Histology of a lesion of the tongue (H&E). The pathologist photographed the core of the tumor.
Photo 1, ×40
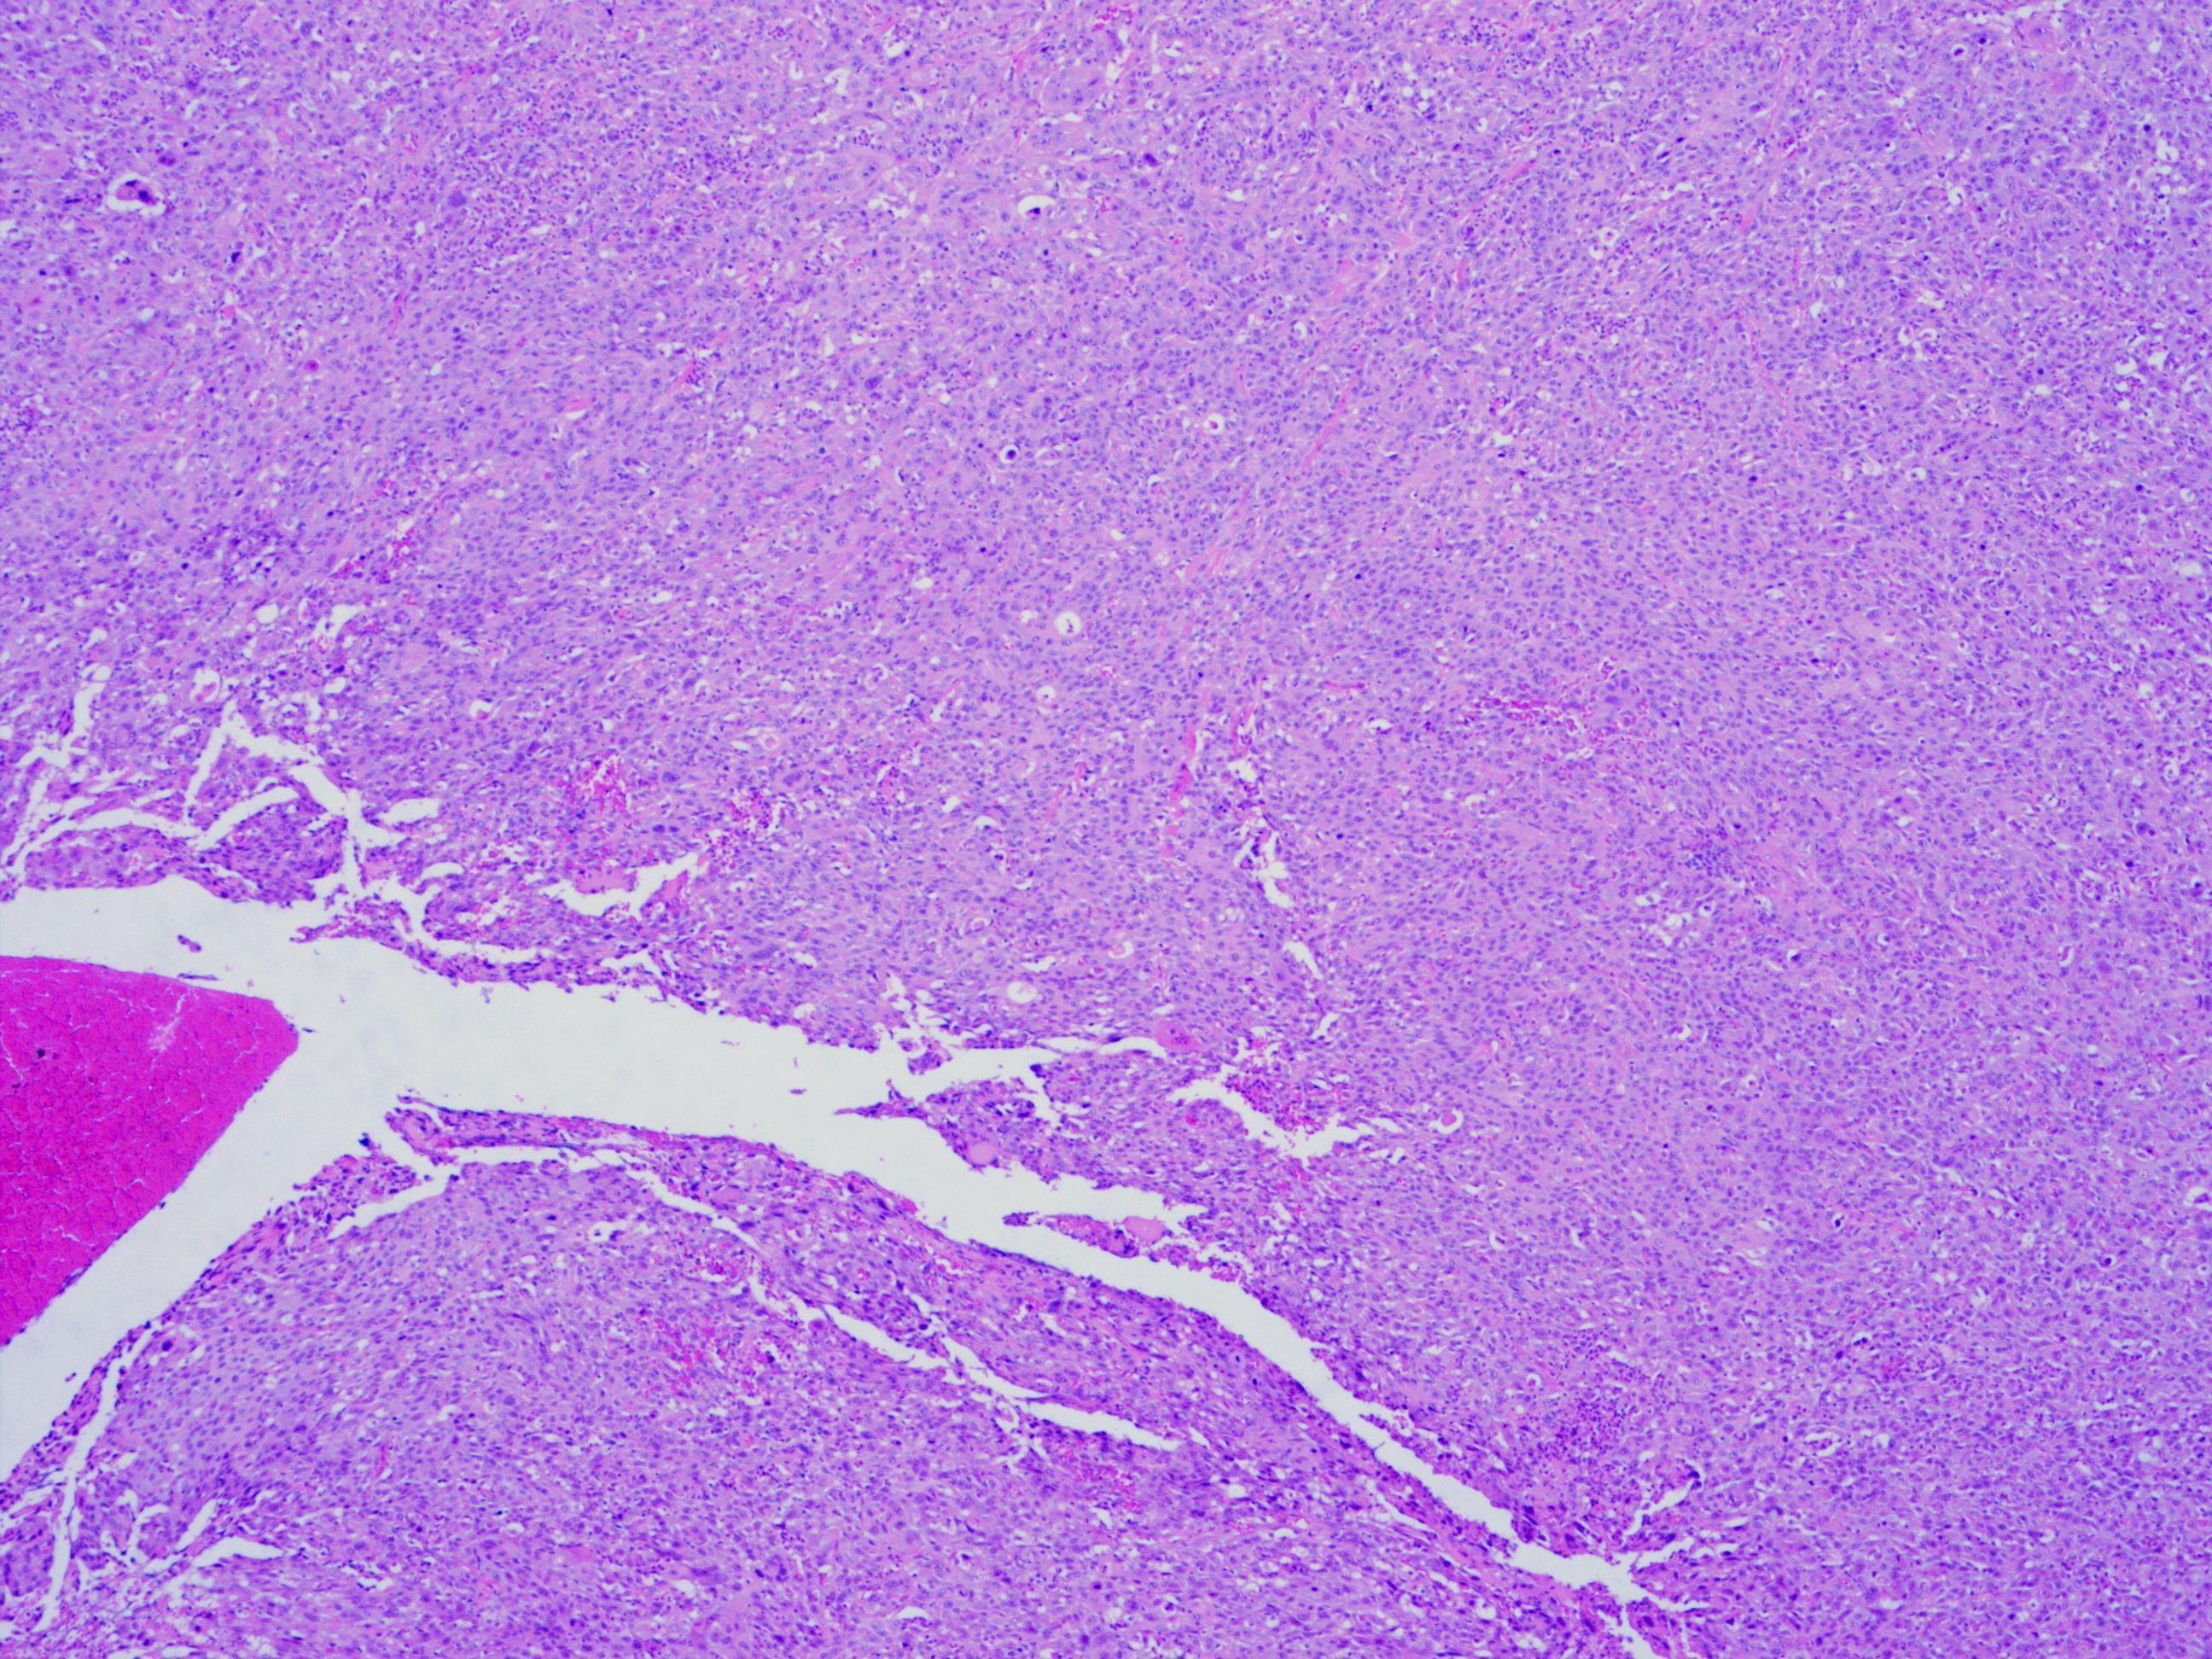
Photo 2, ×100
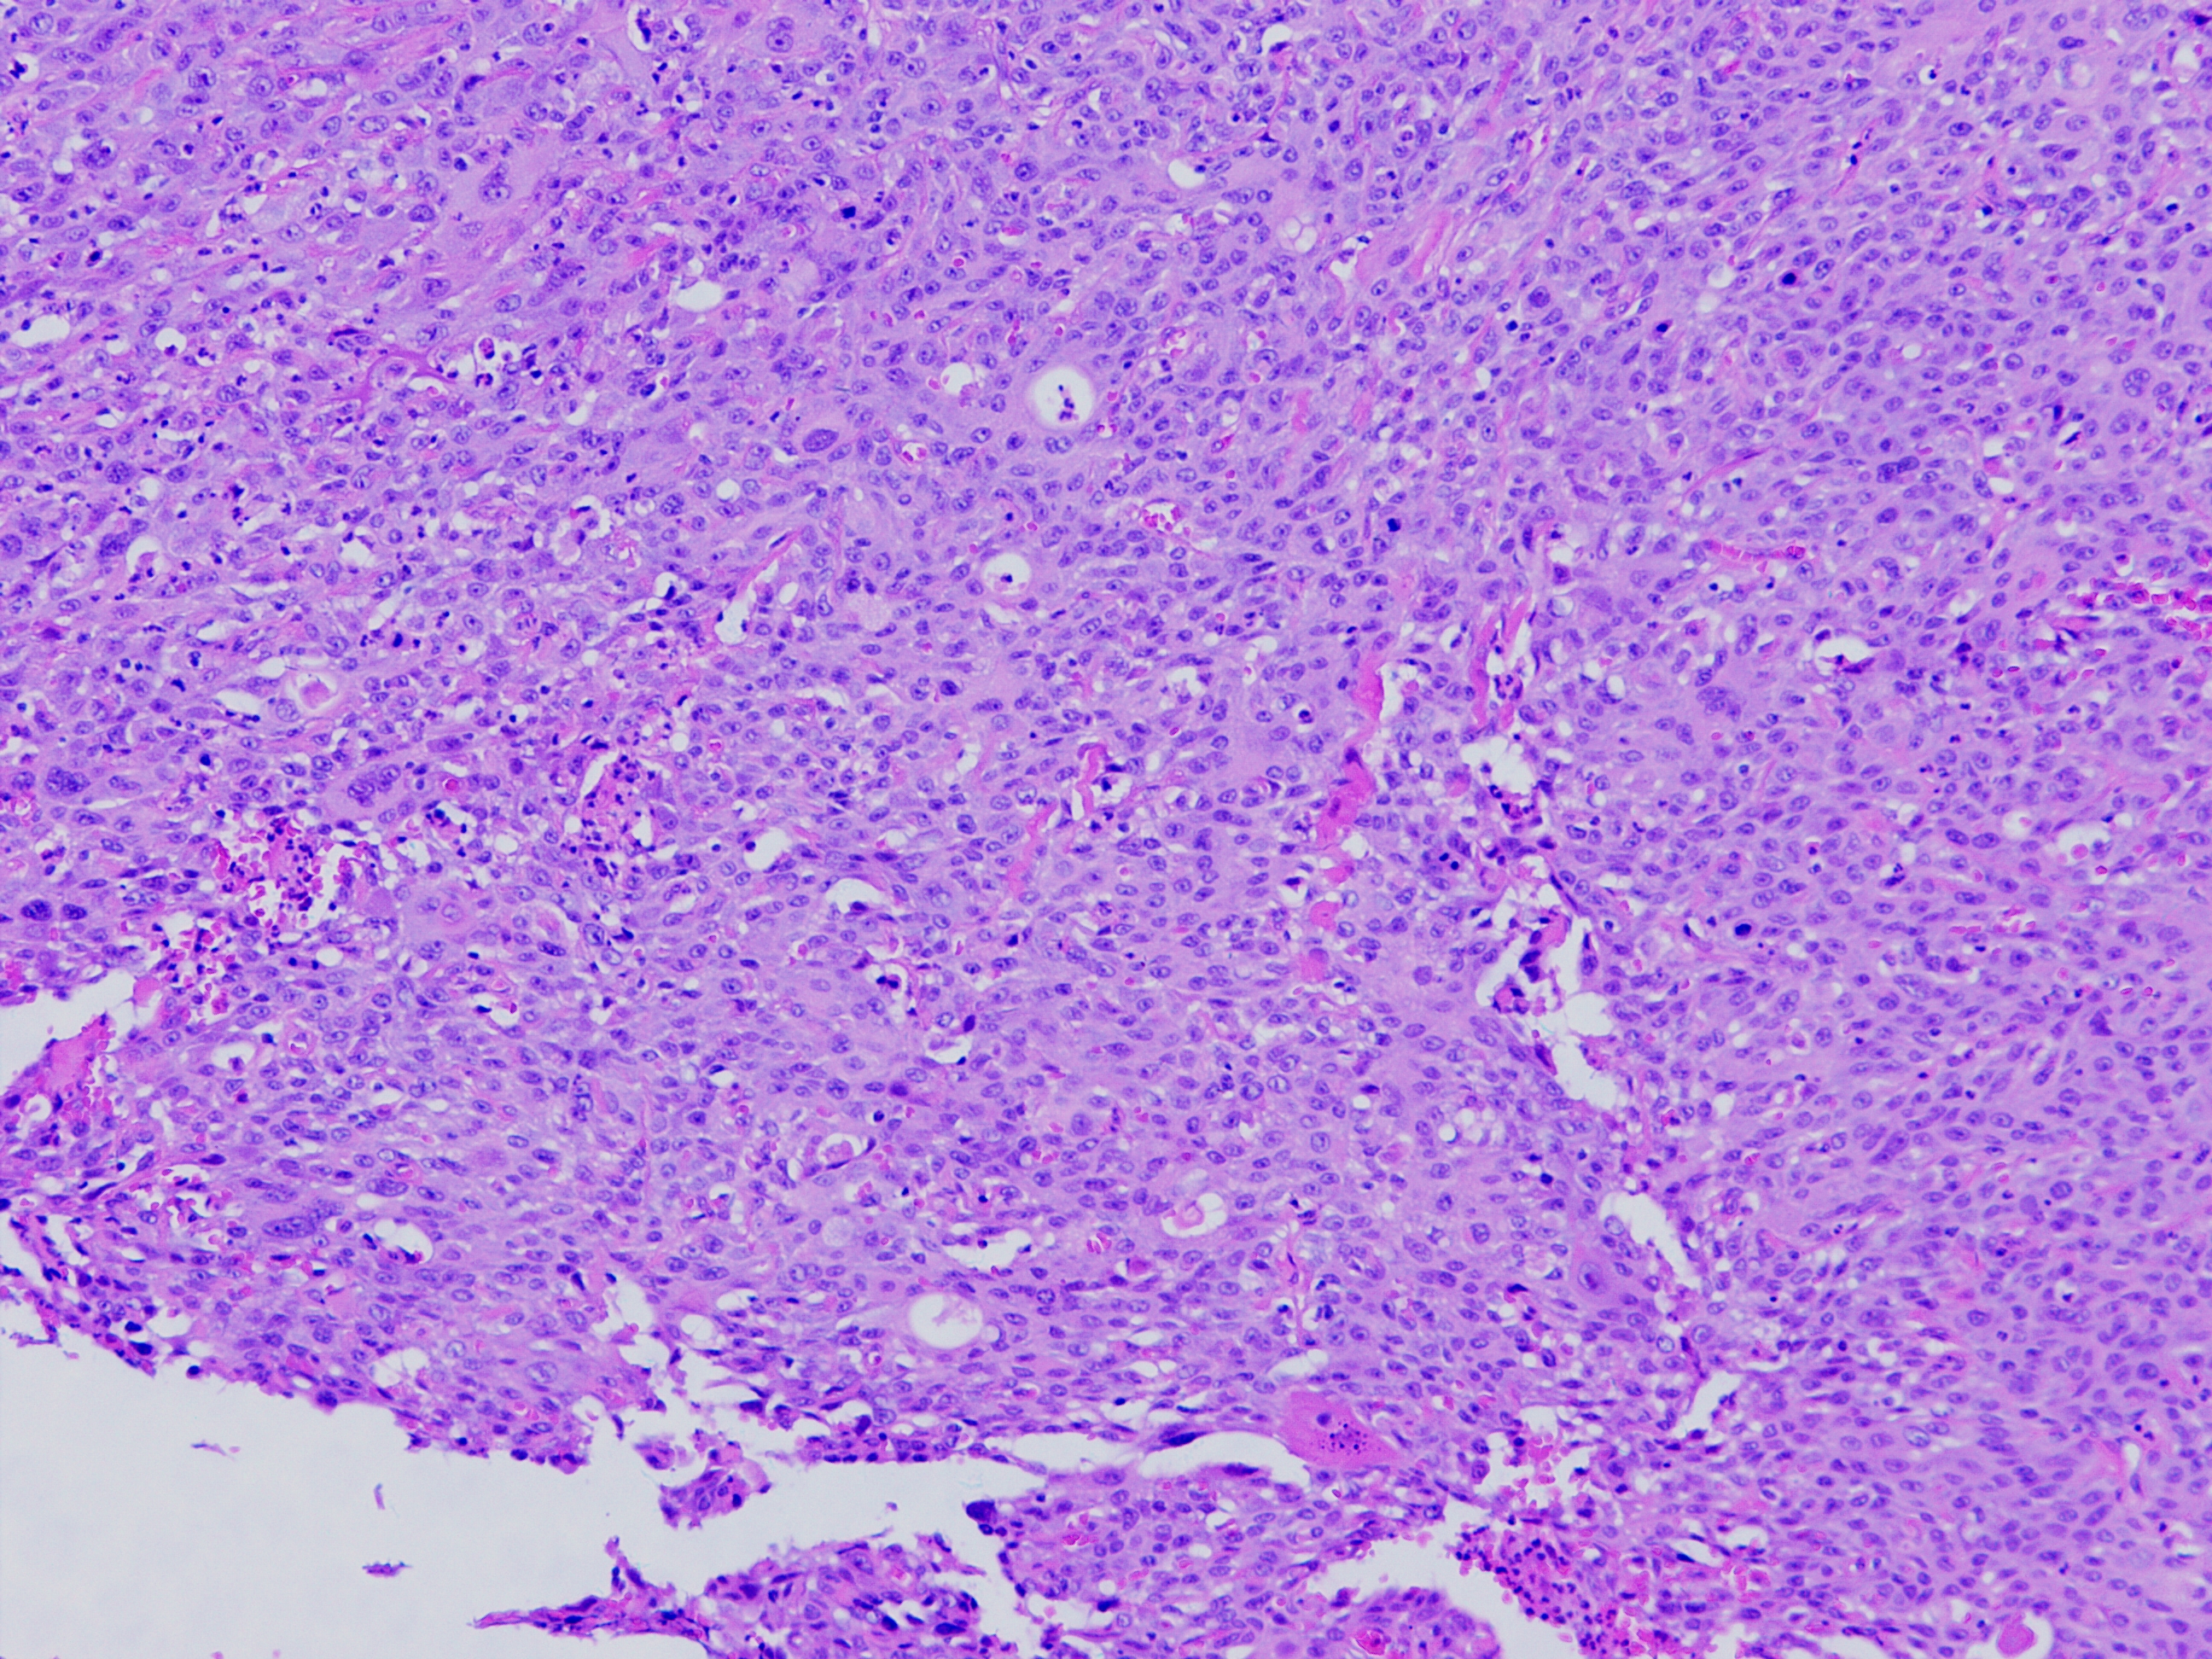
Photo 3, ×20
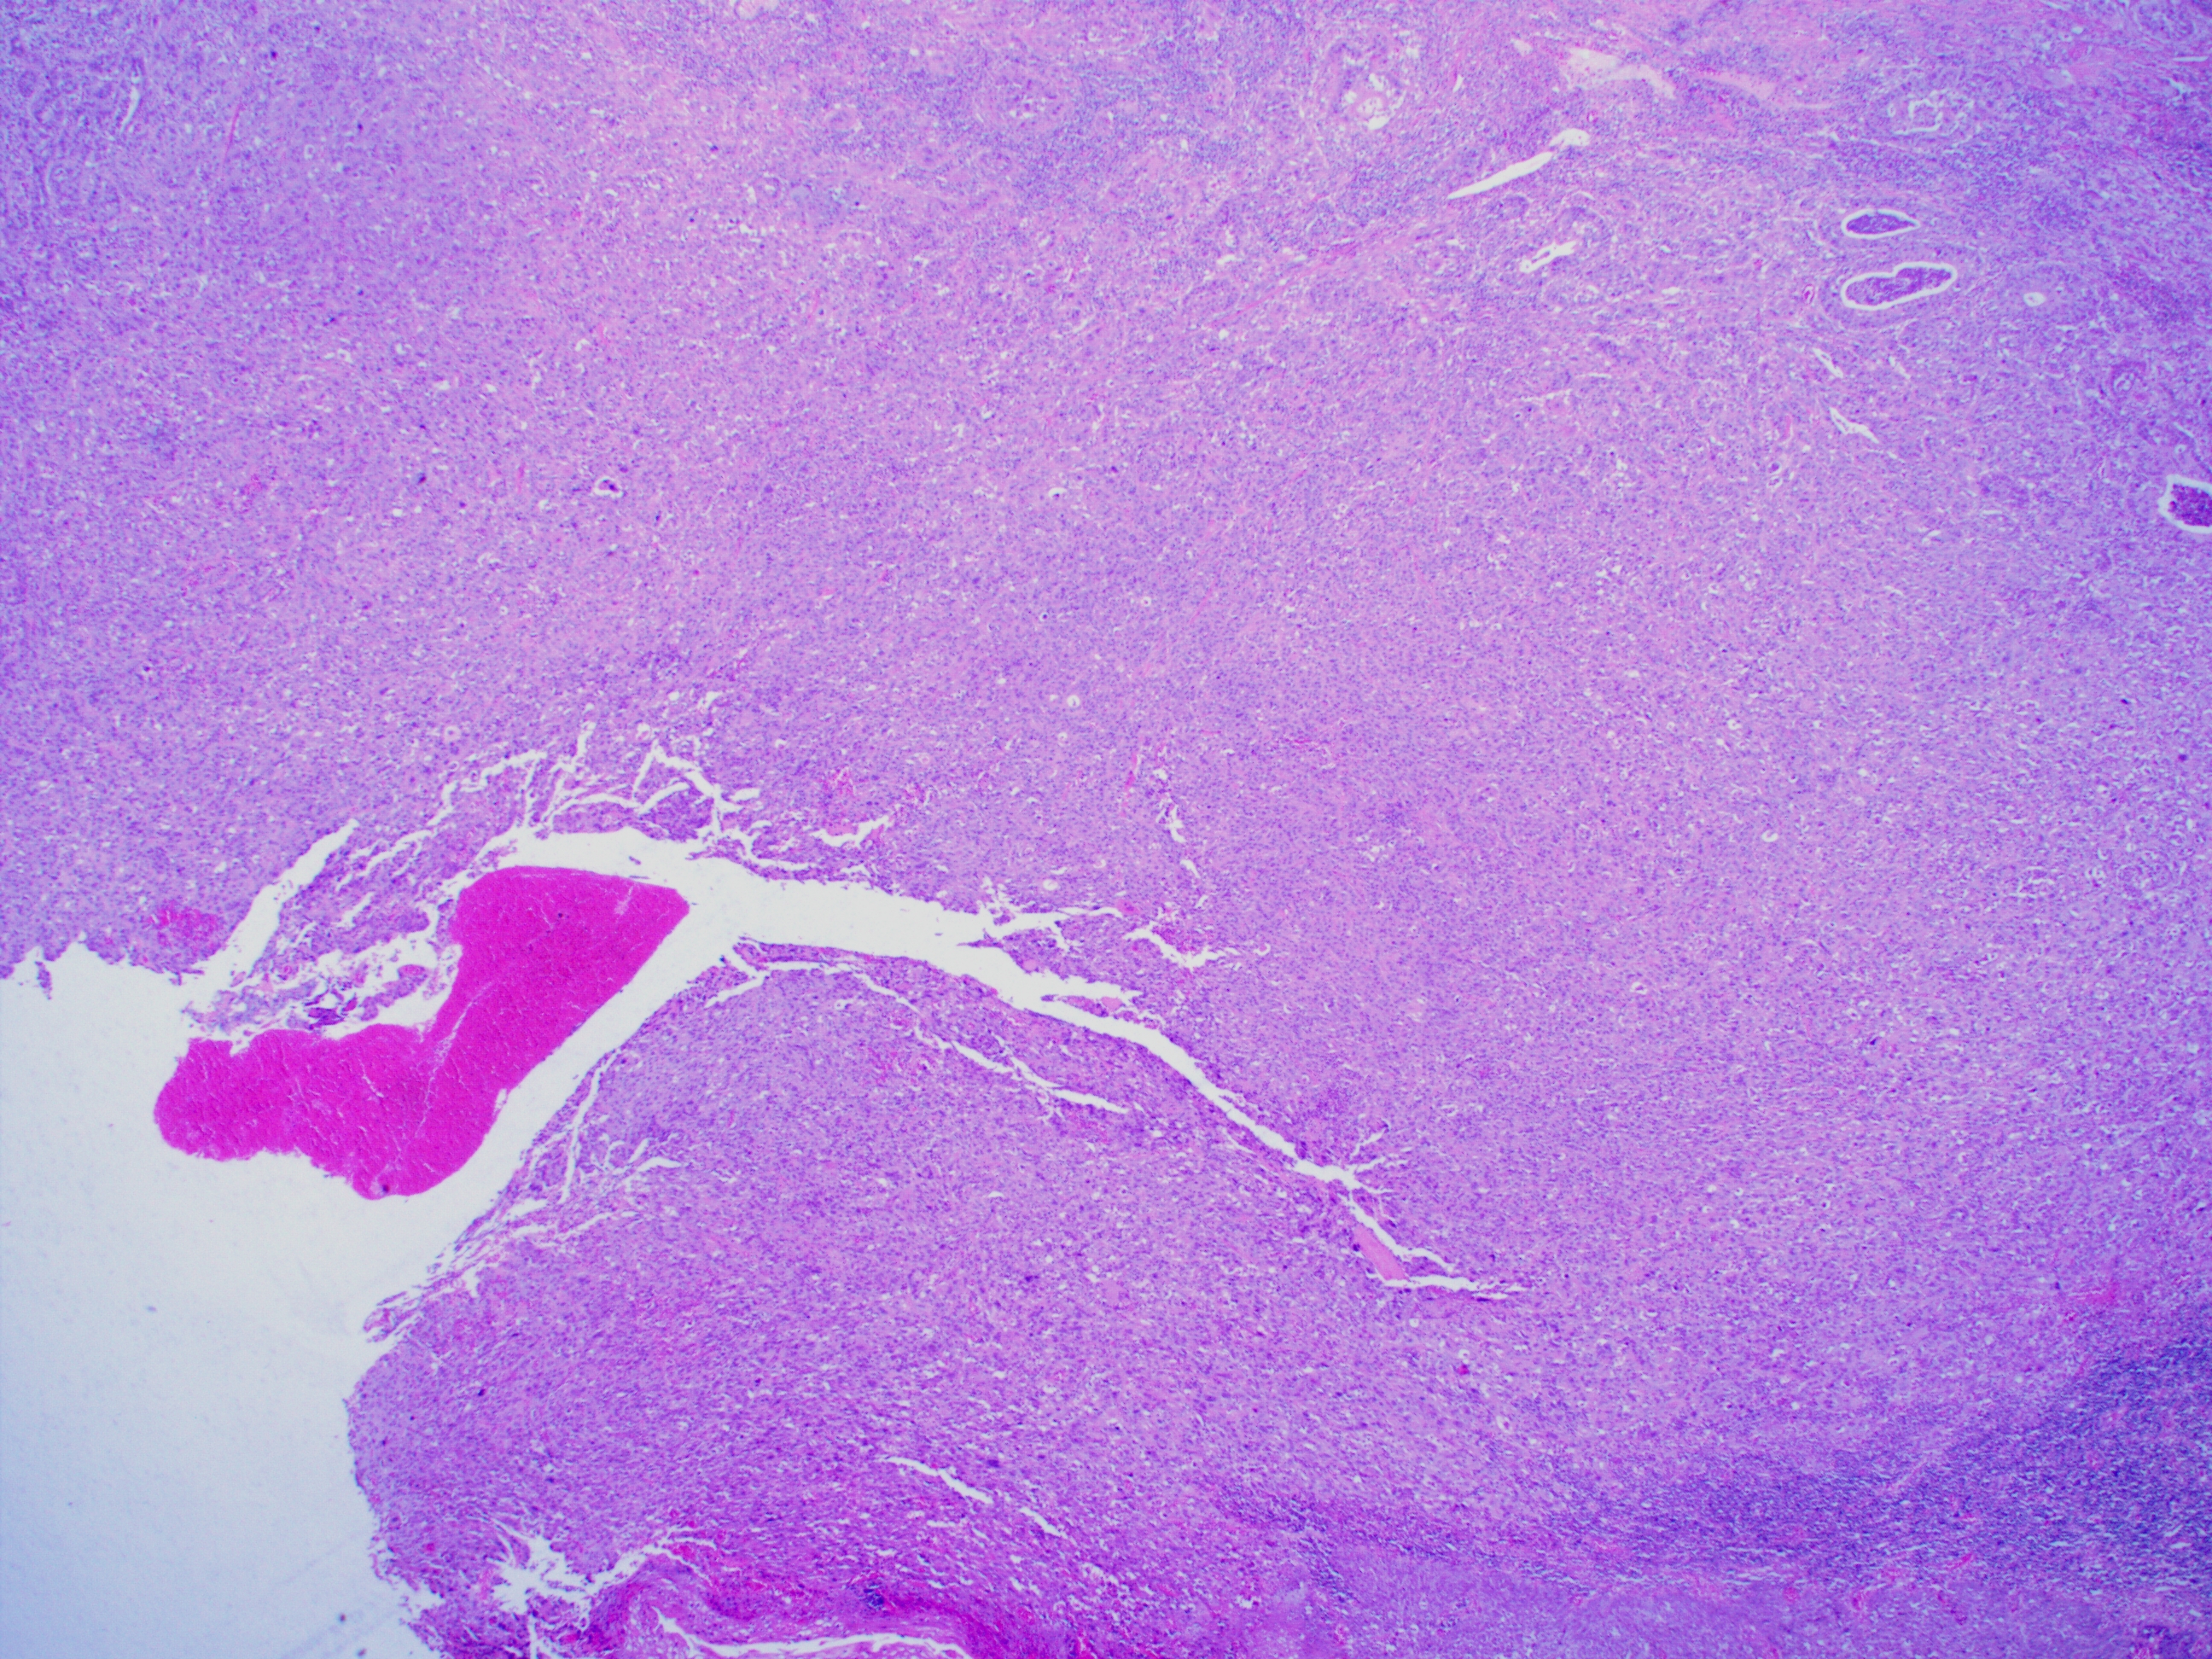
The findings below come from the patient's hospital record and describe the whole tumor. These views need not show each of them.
{
  "diagnosis": "squamous cell carcinoma",
  "differentiation": "poorly differentiated",
  "recorded_in_chart": {
    "perineural_invasion": false,
    "vascular_invasion": false,
    "lymph_node_metastasis": true,
    "resection_margin": "clear of tumor"
  }
}